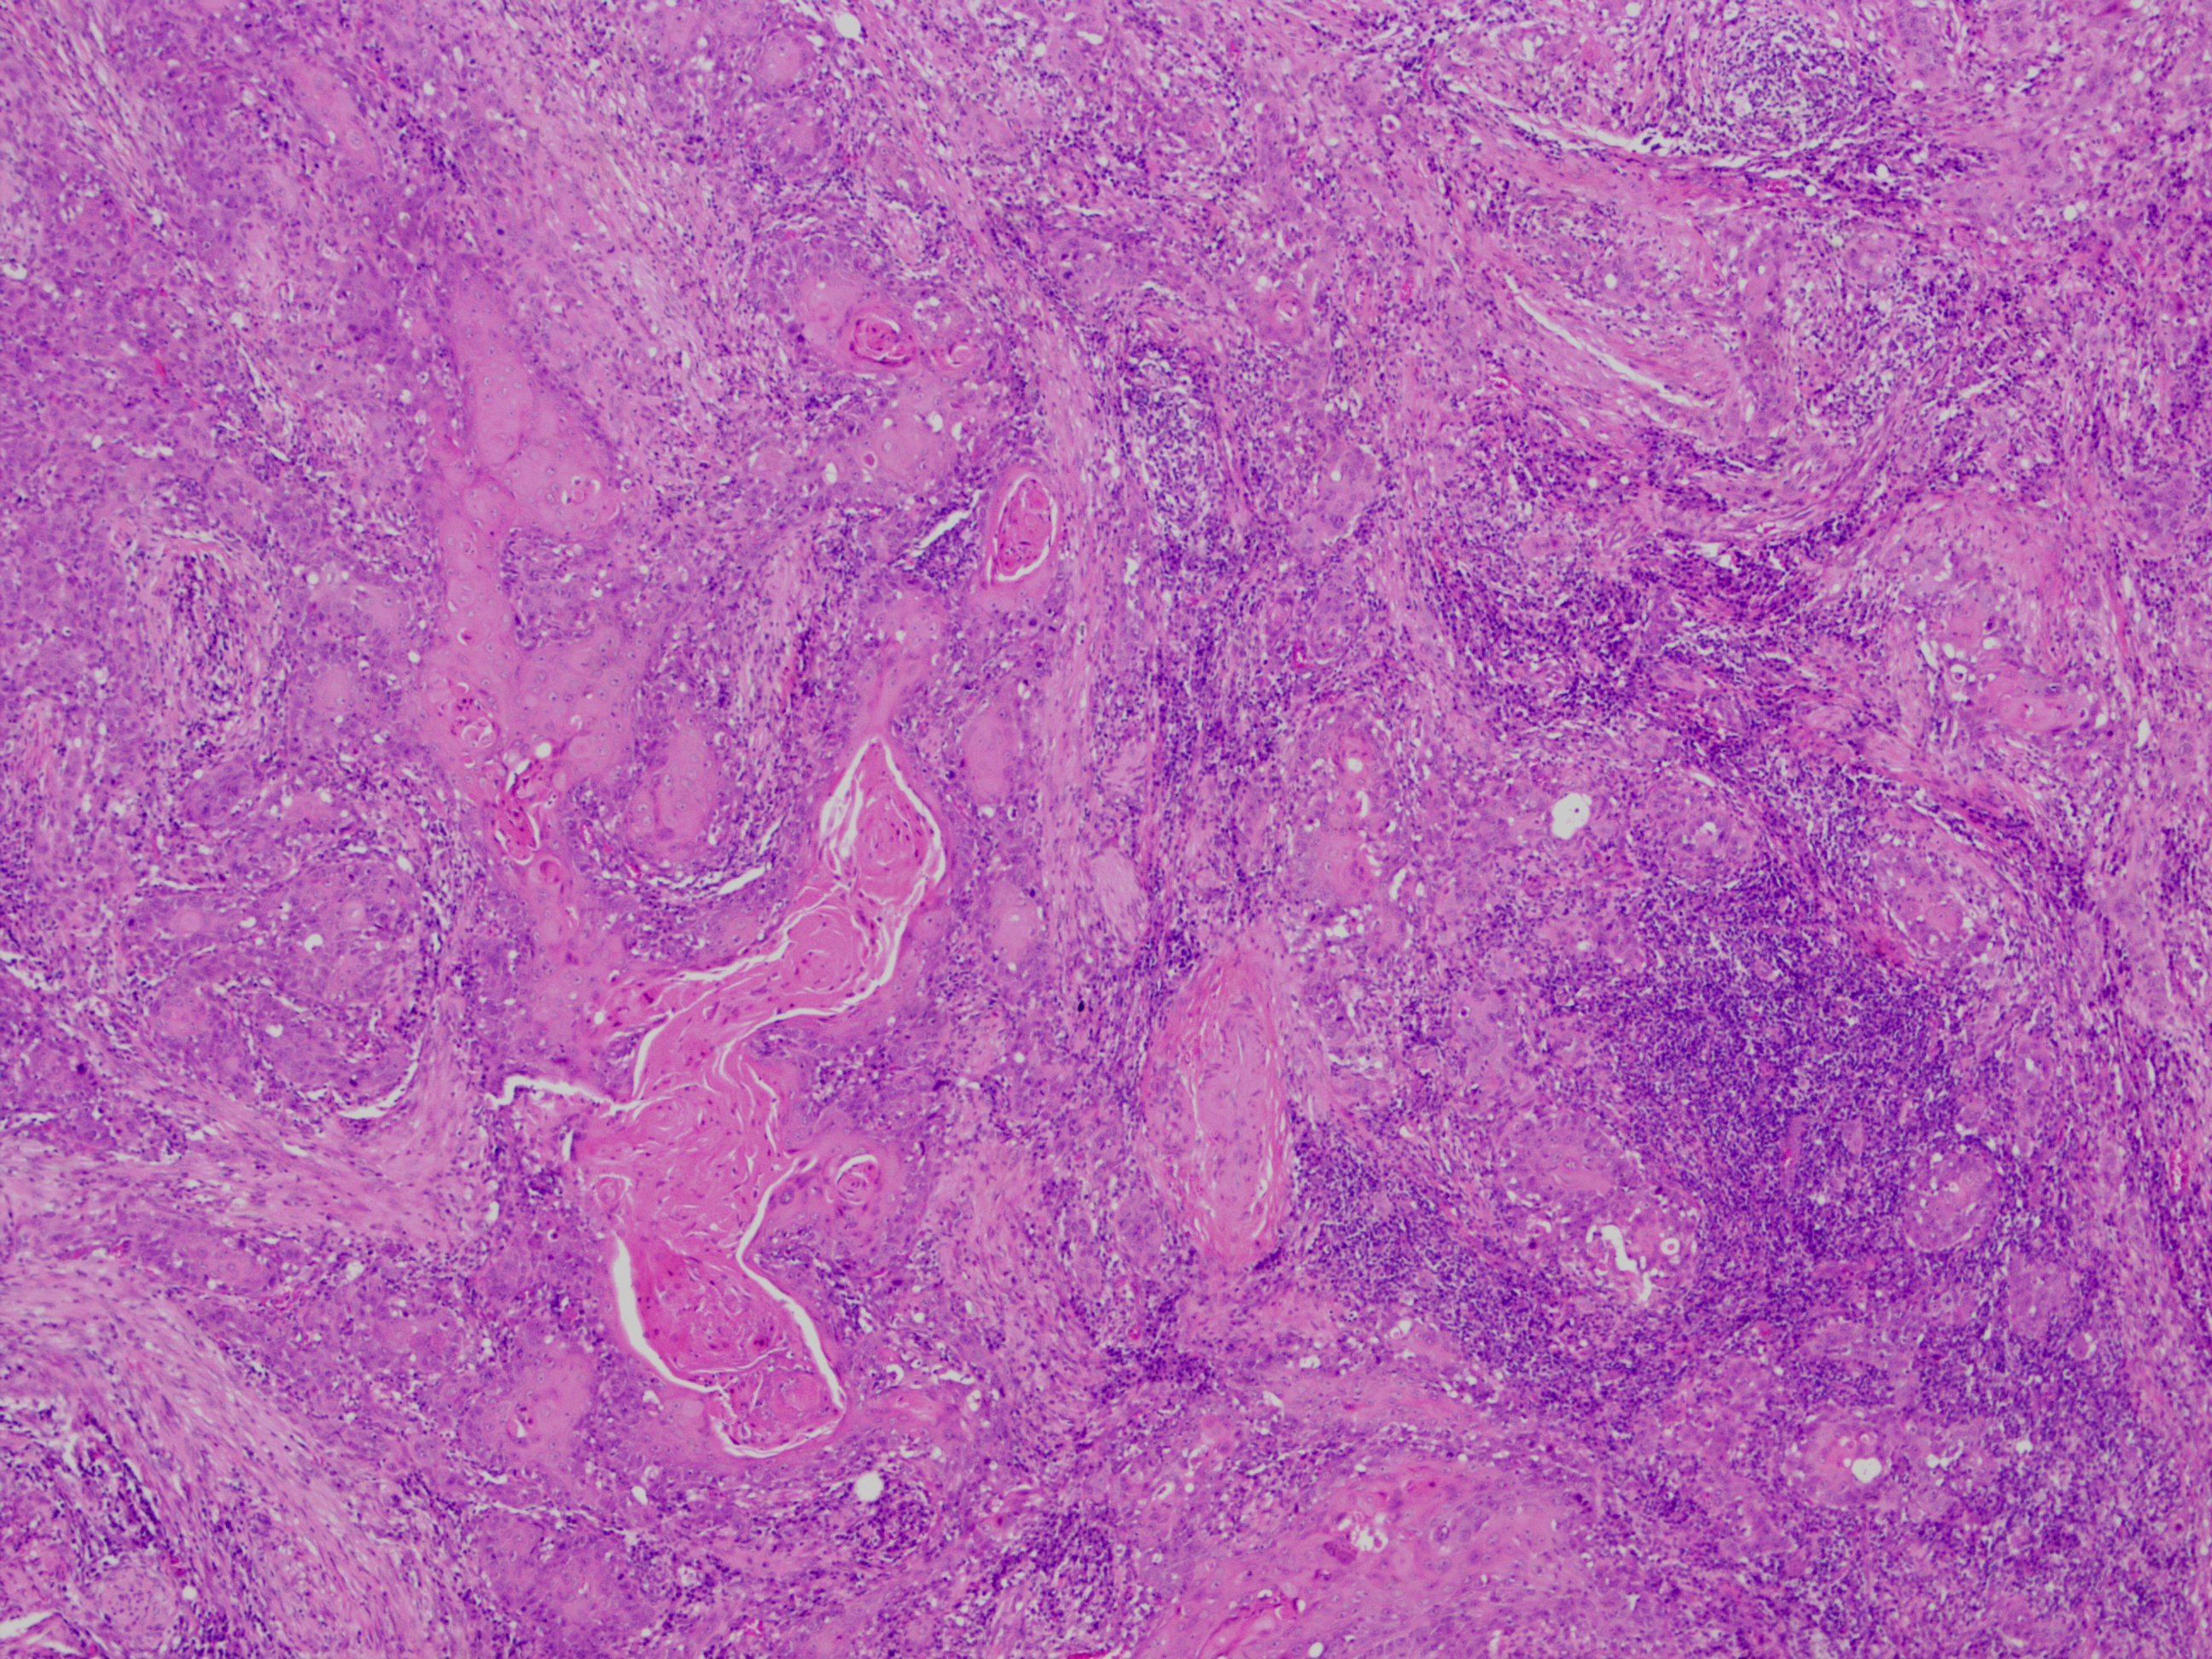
Above: original magnification ×40.
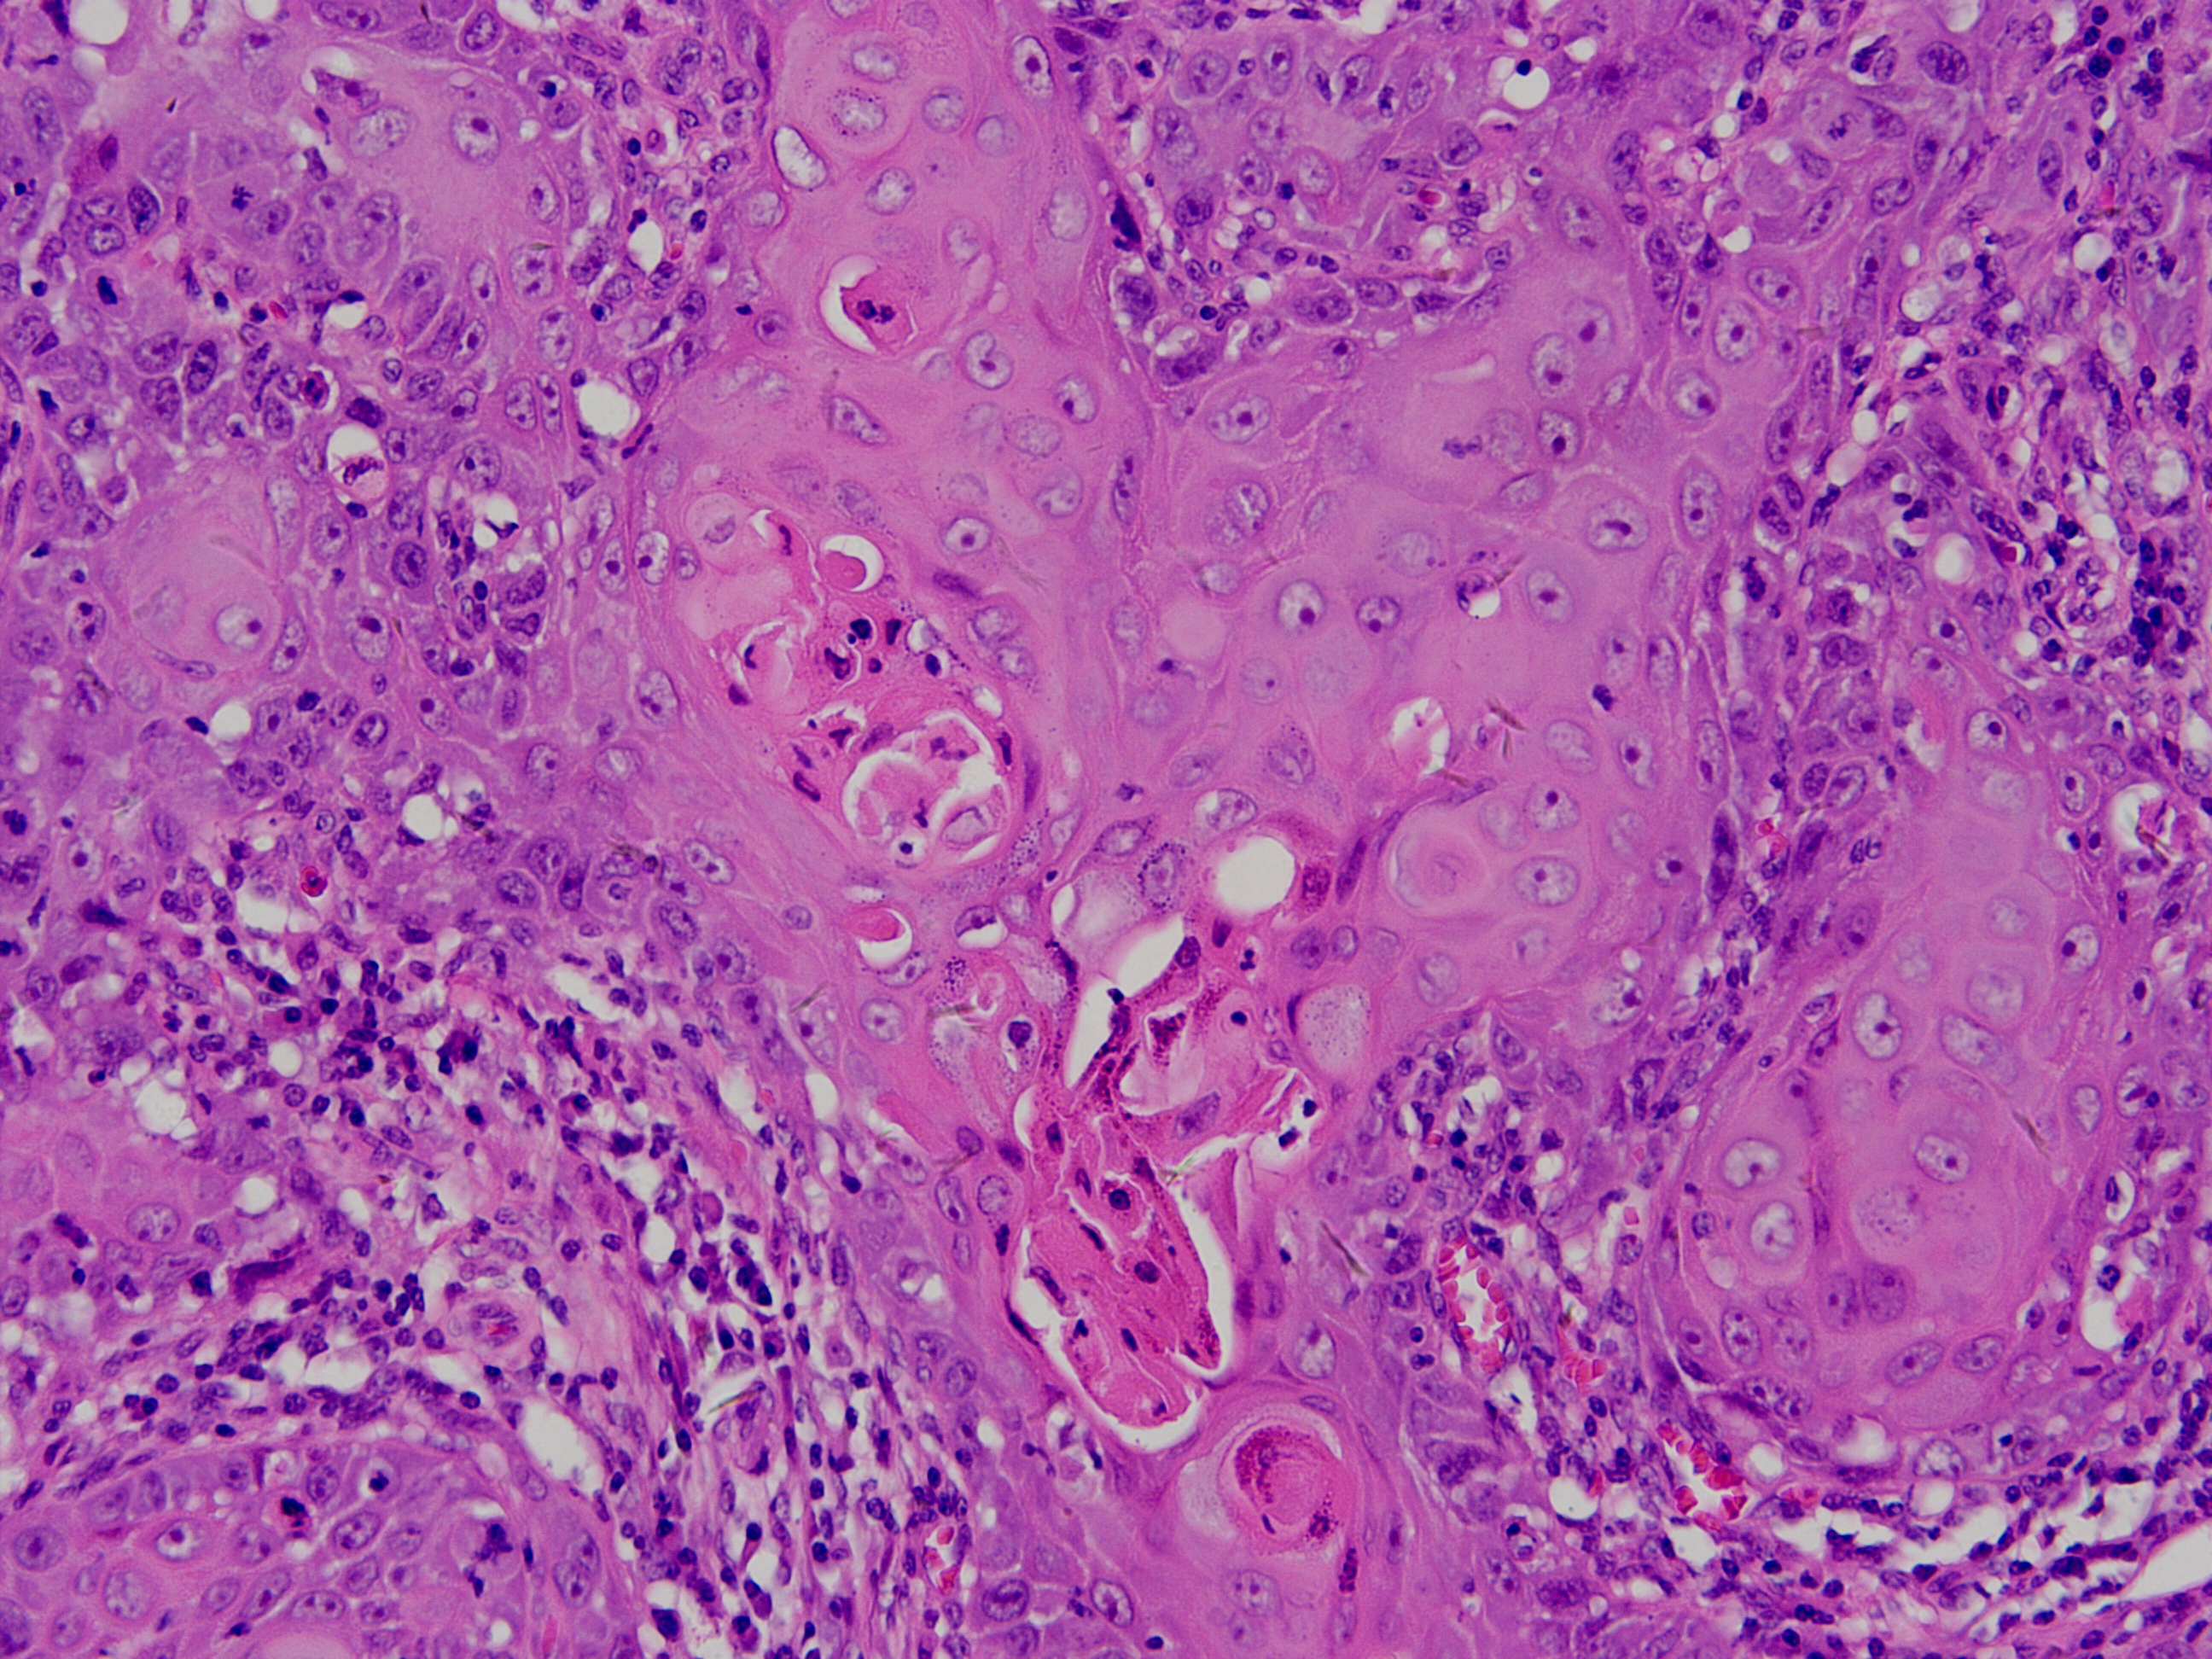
Above: original magnification ×200.
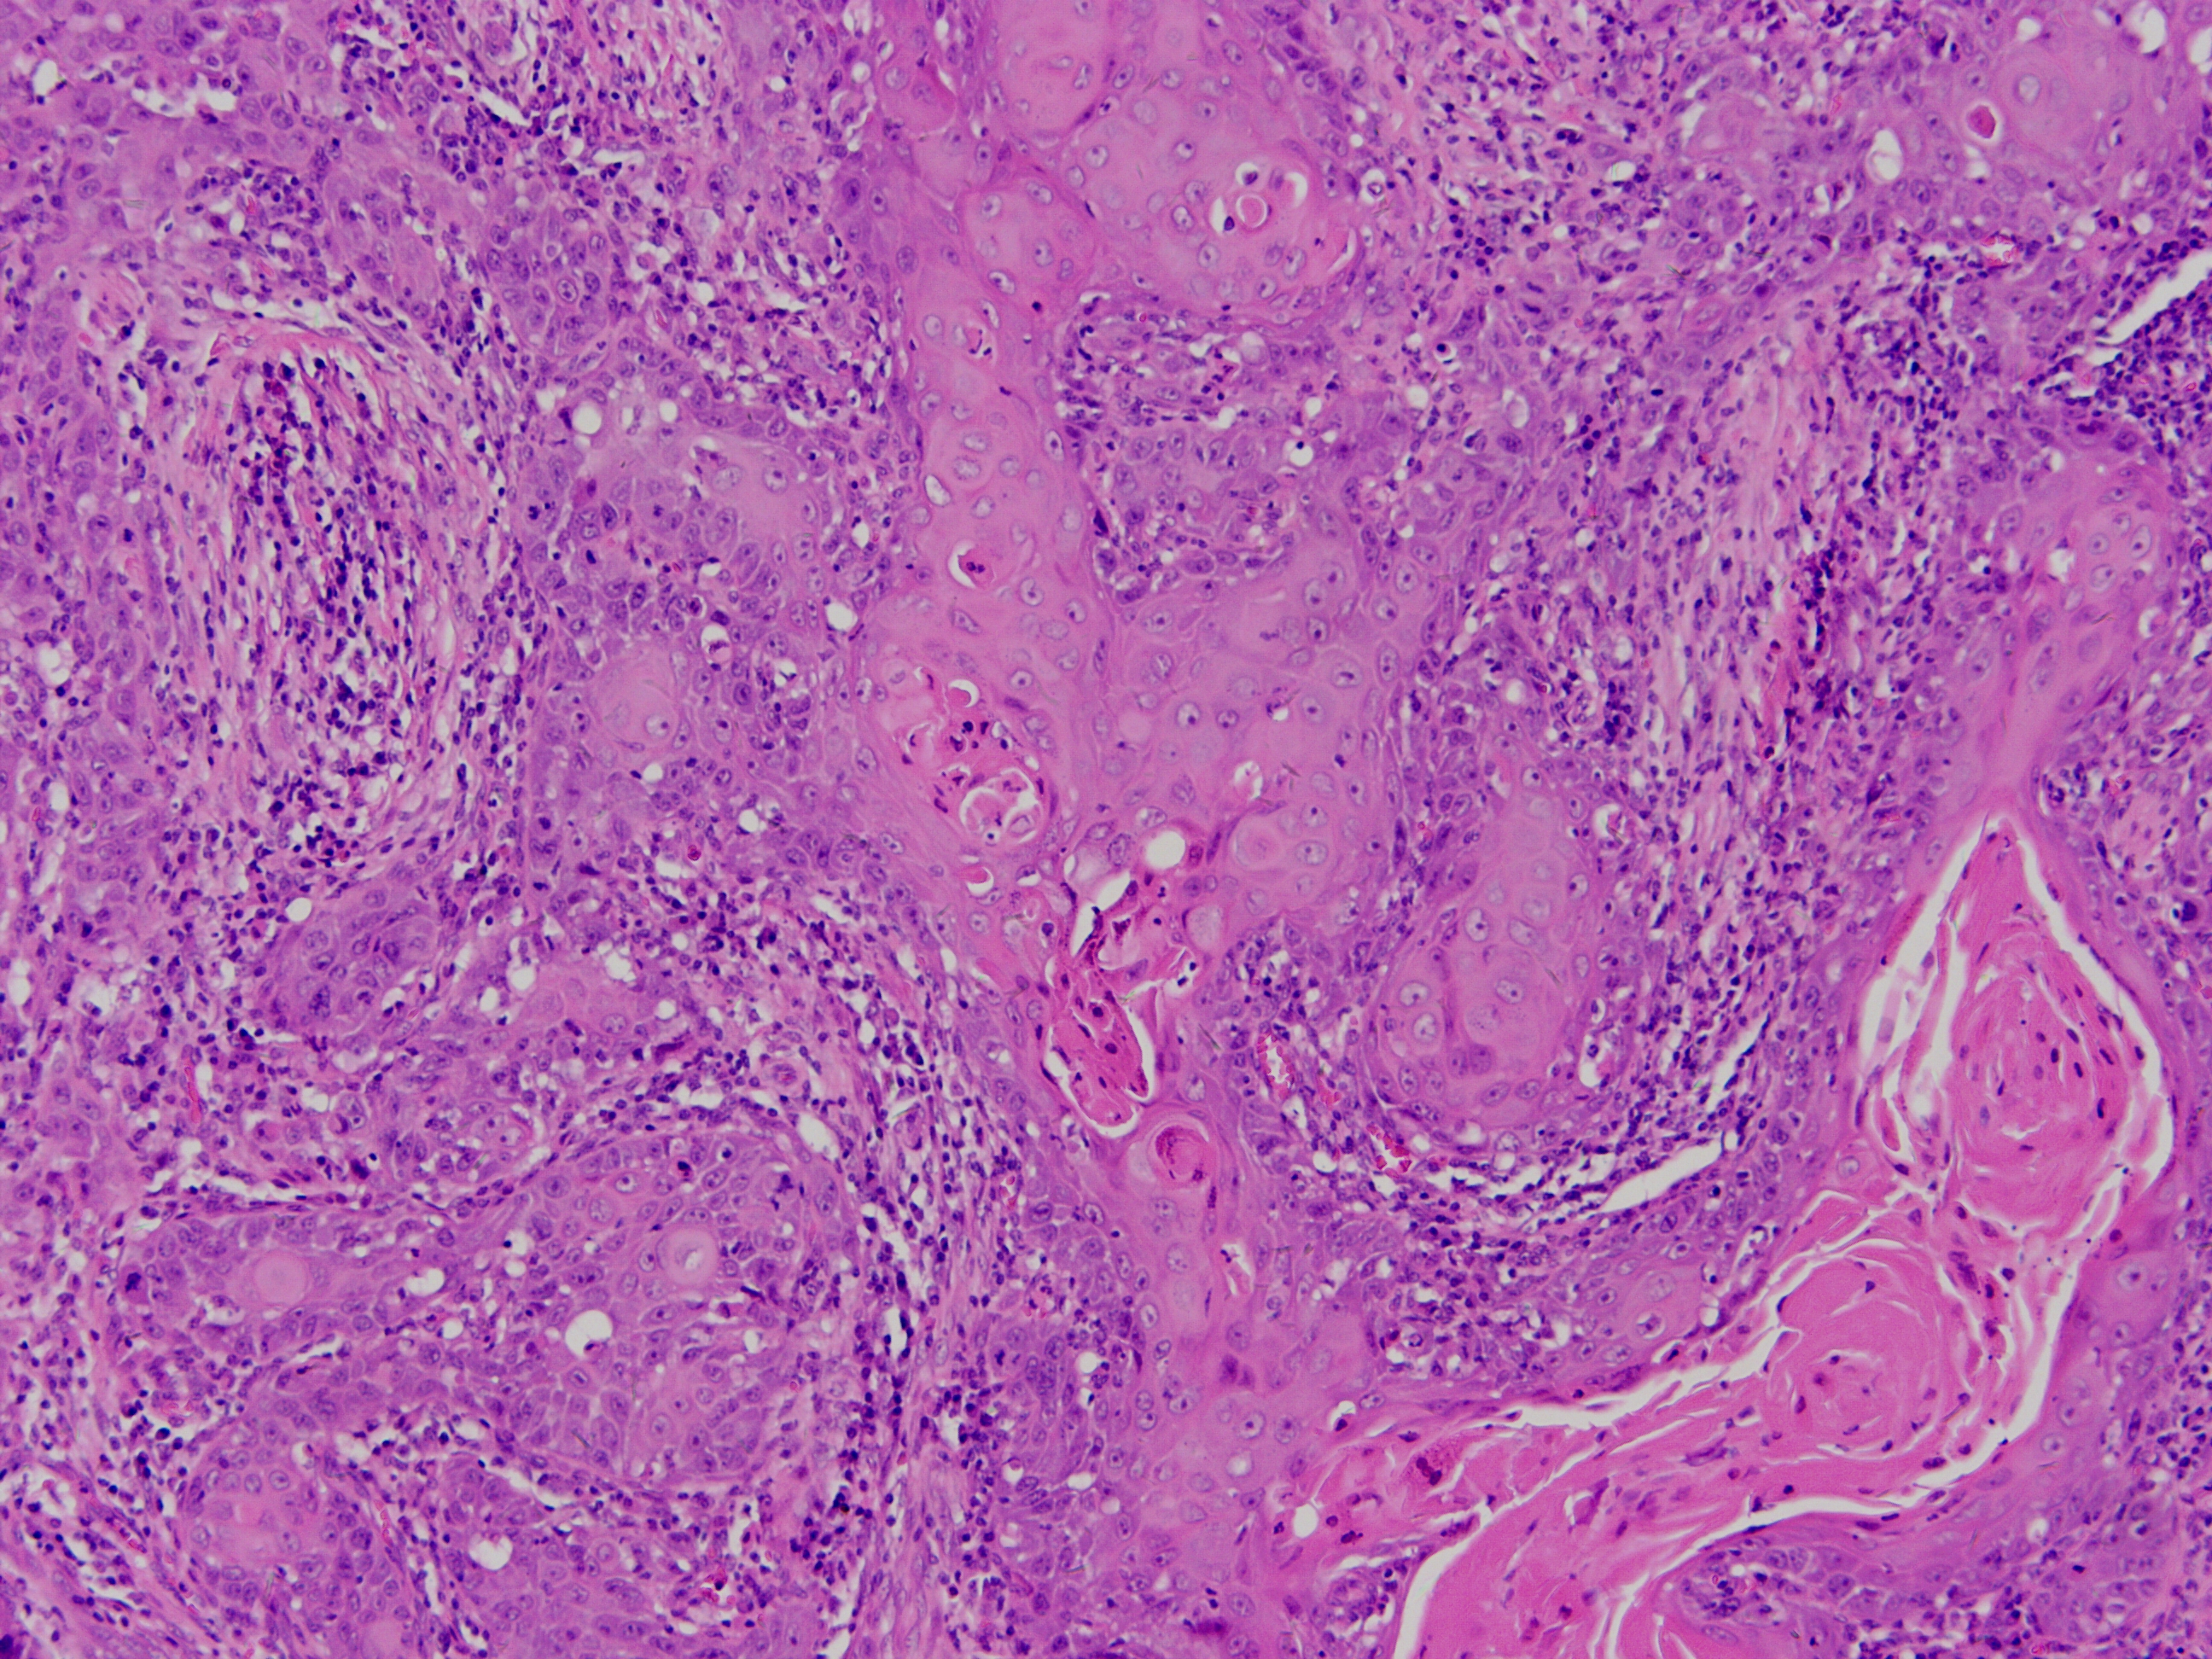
Above: original magnification ×100.
Histology of a lesion of the gingiva or jaw (H&E). The pathologist photographed the core of the tumor.
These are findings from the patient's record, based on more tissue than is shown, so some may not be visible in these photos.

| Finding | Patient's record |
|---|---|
| Diagnosis | squamous cell carcinoma |
| Perineural invasion (PNI) | noted |
| Vascular invasion | not noted |
| Metastasis to head and neck lymph nodes | noted |
| Surgical margin | clear of tumor |